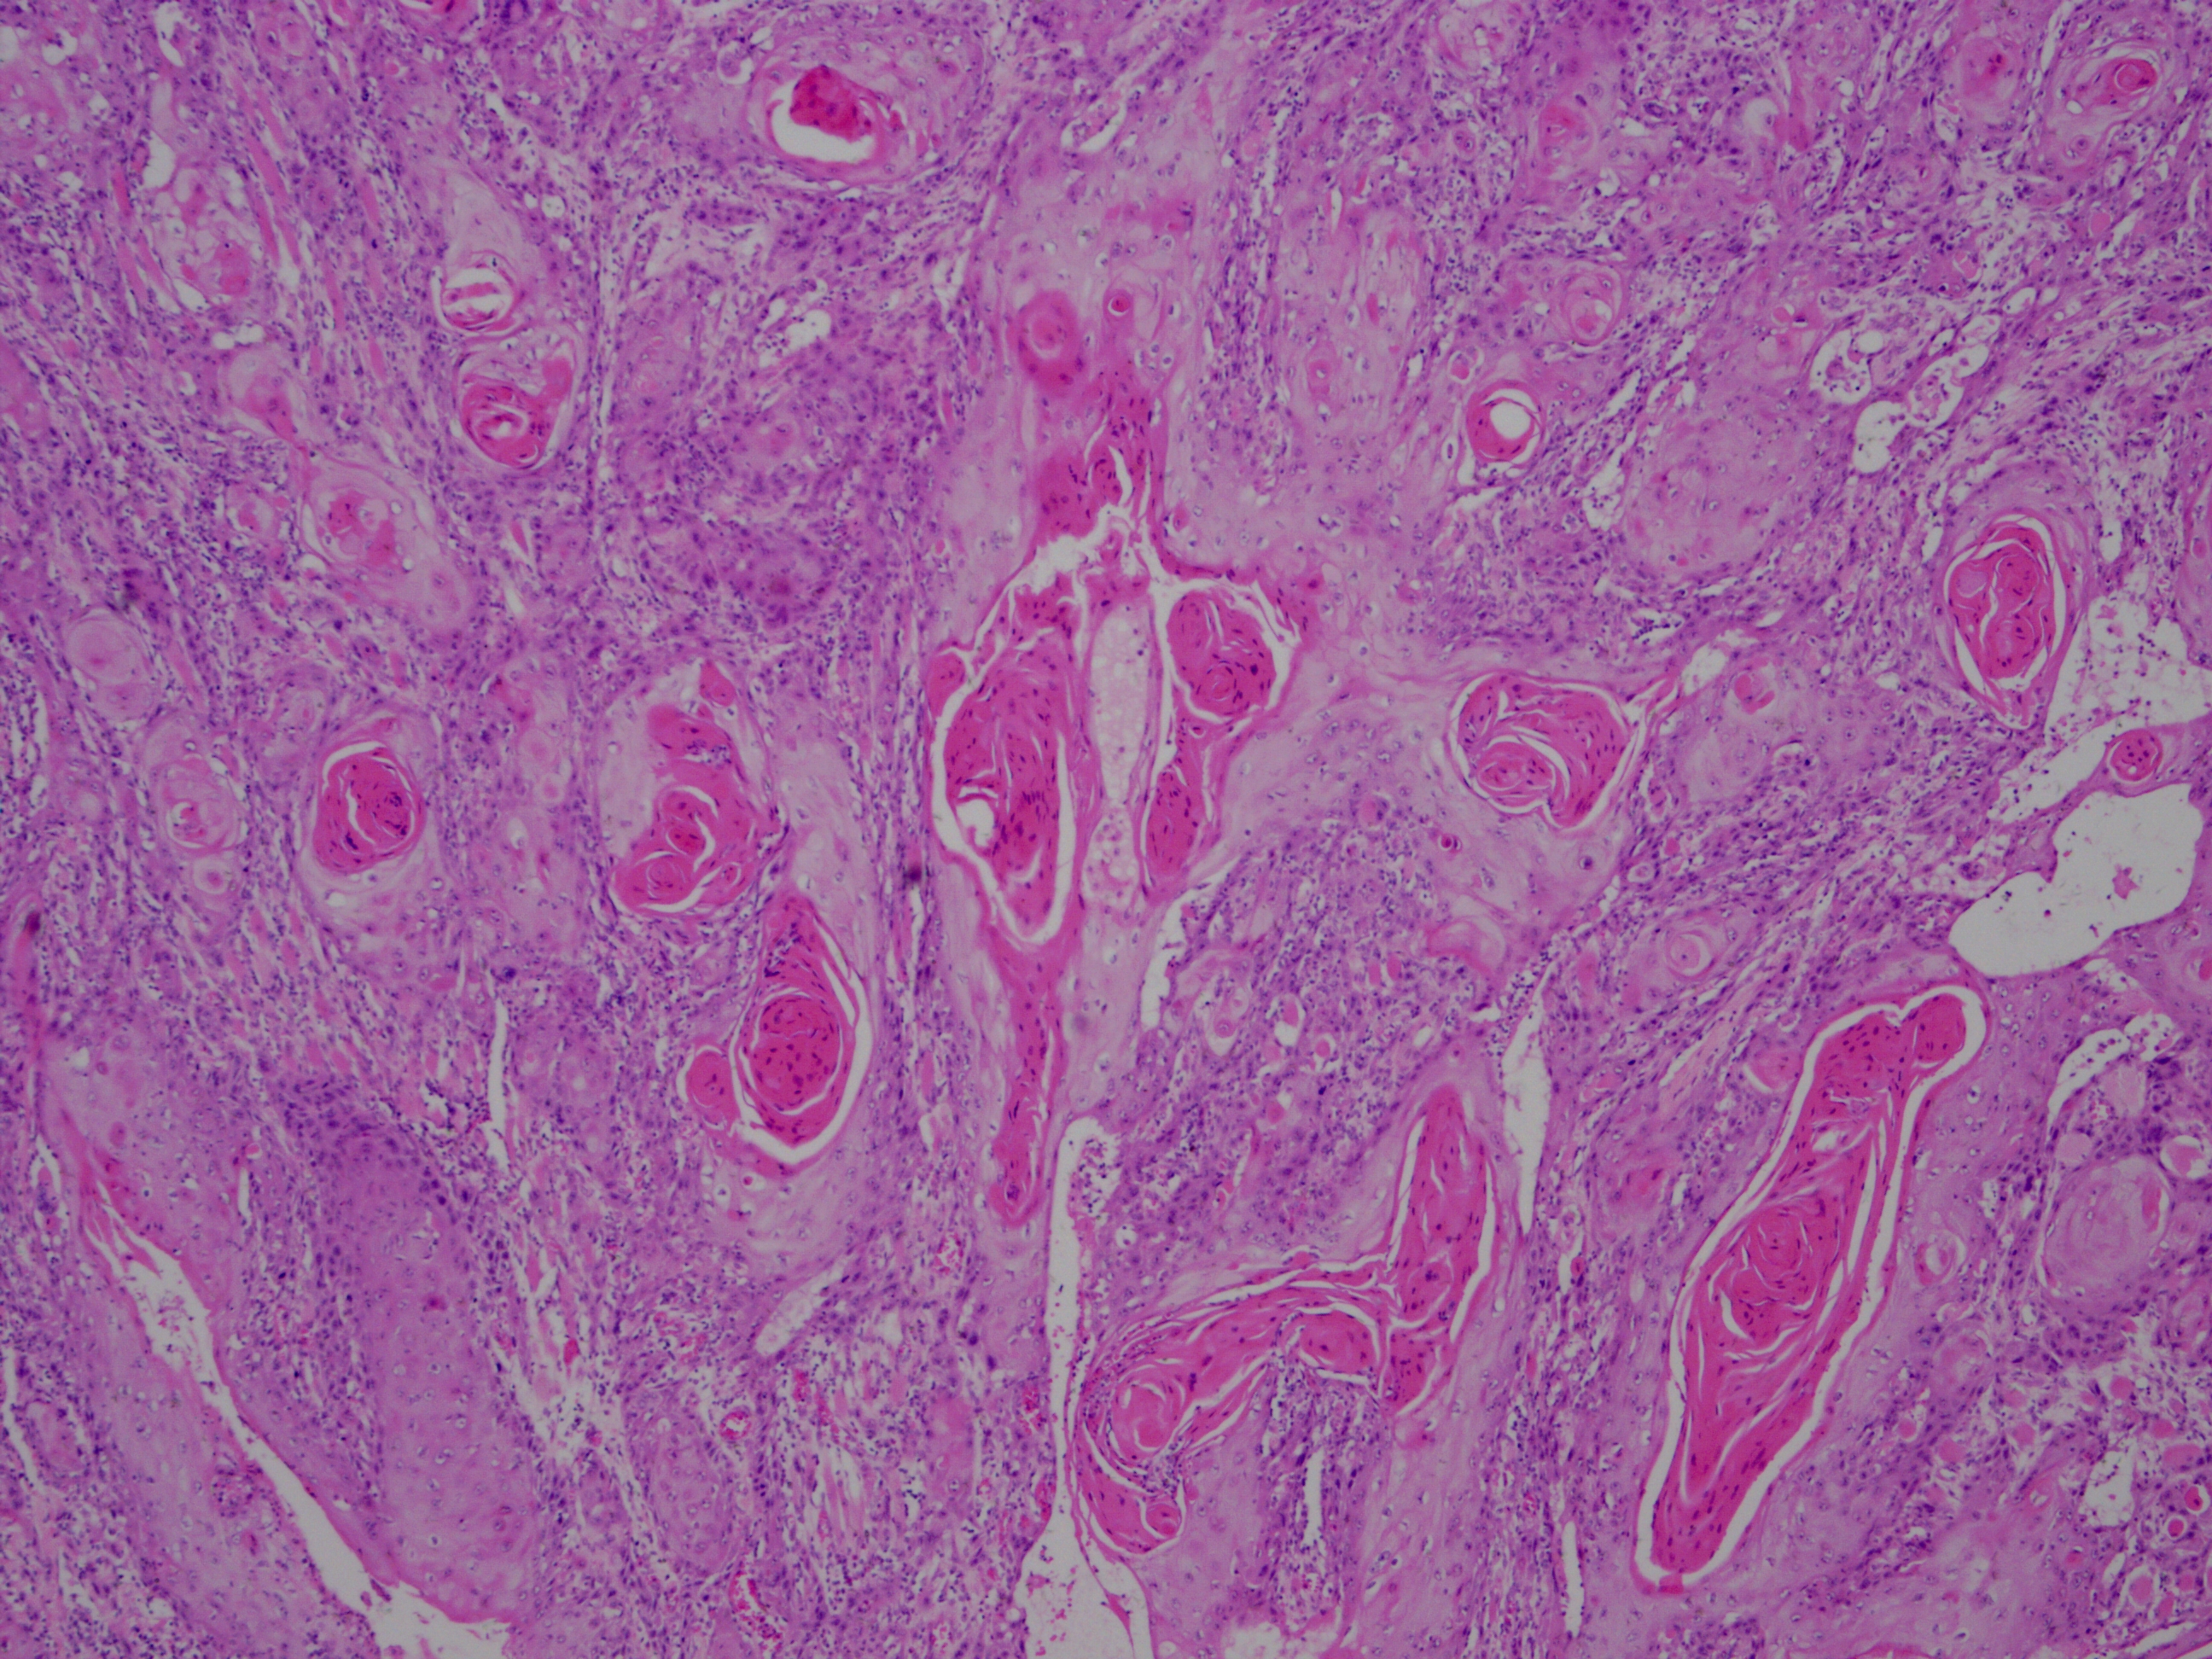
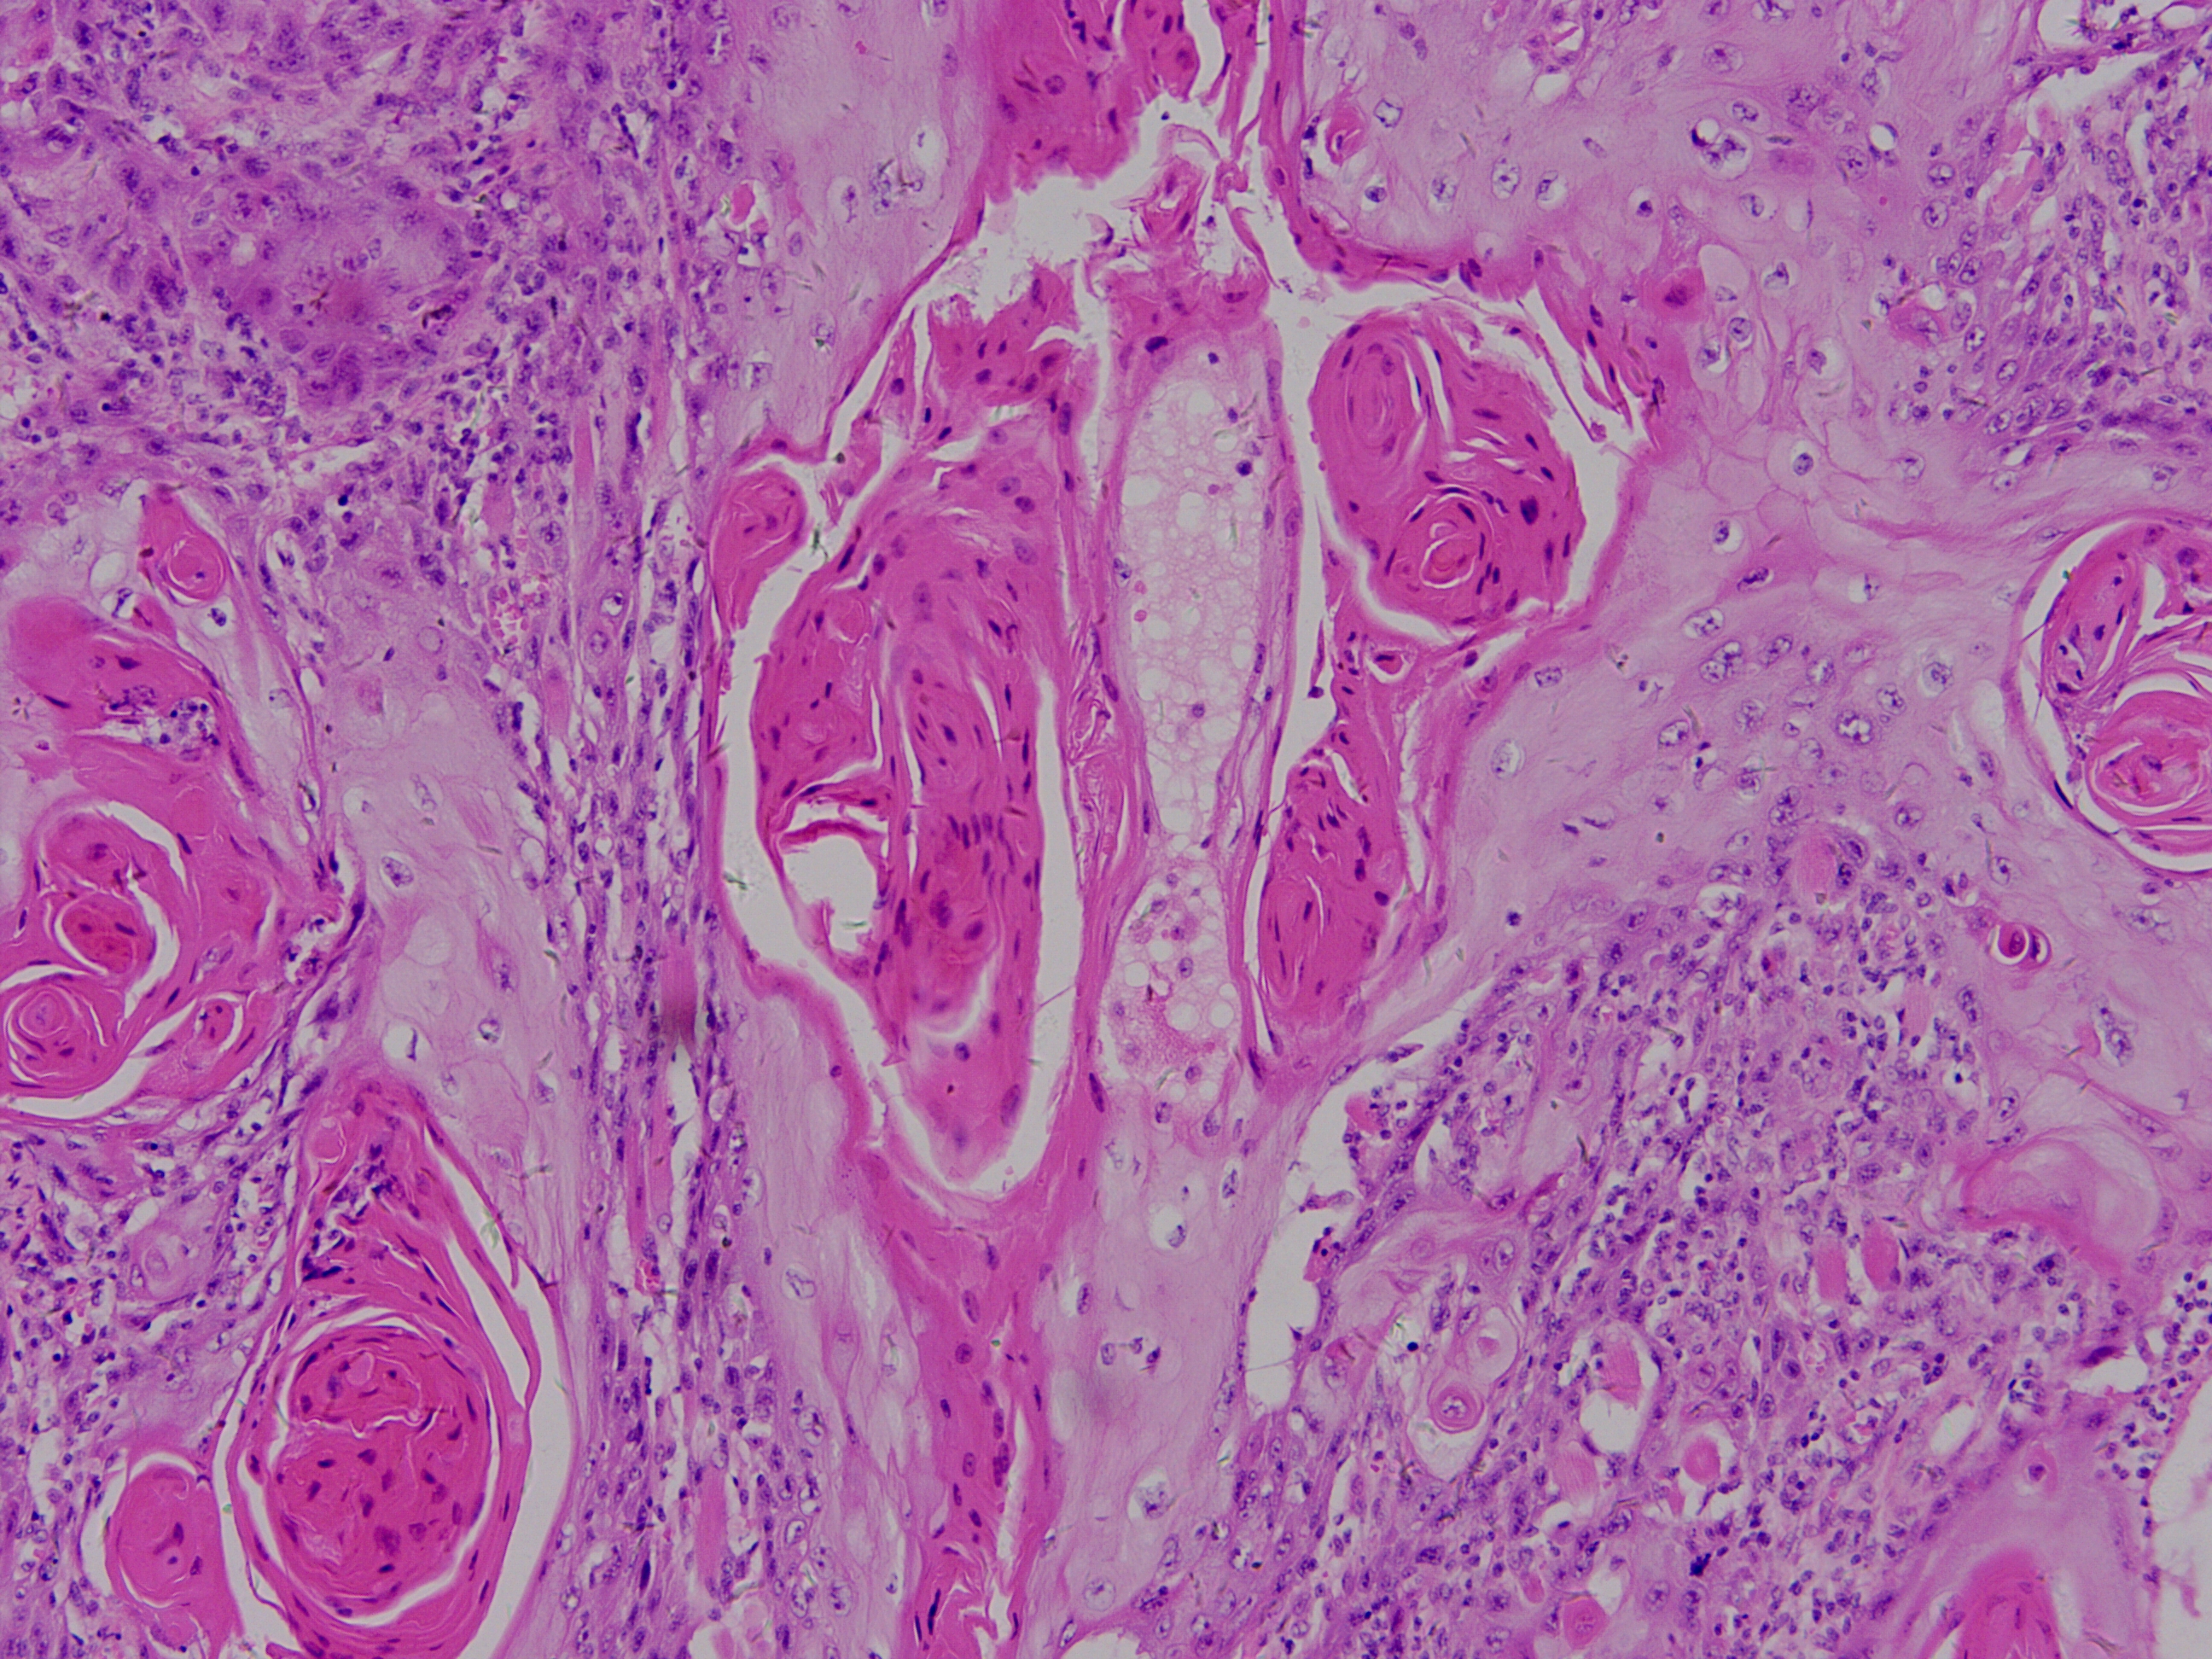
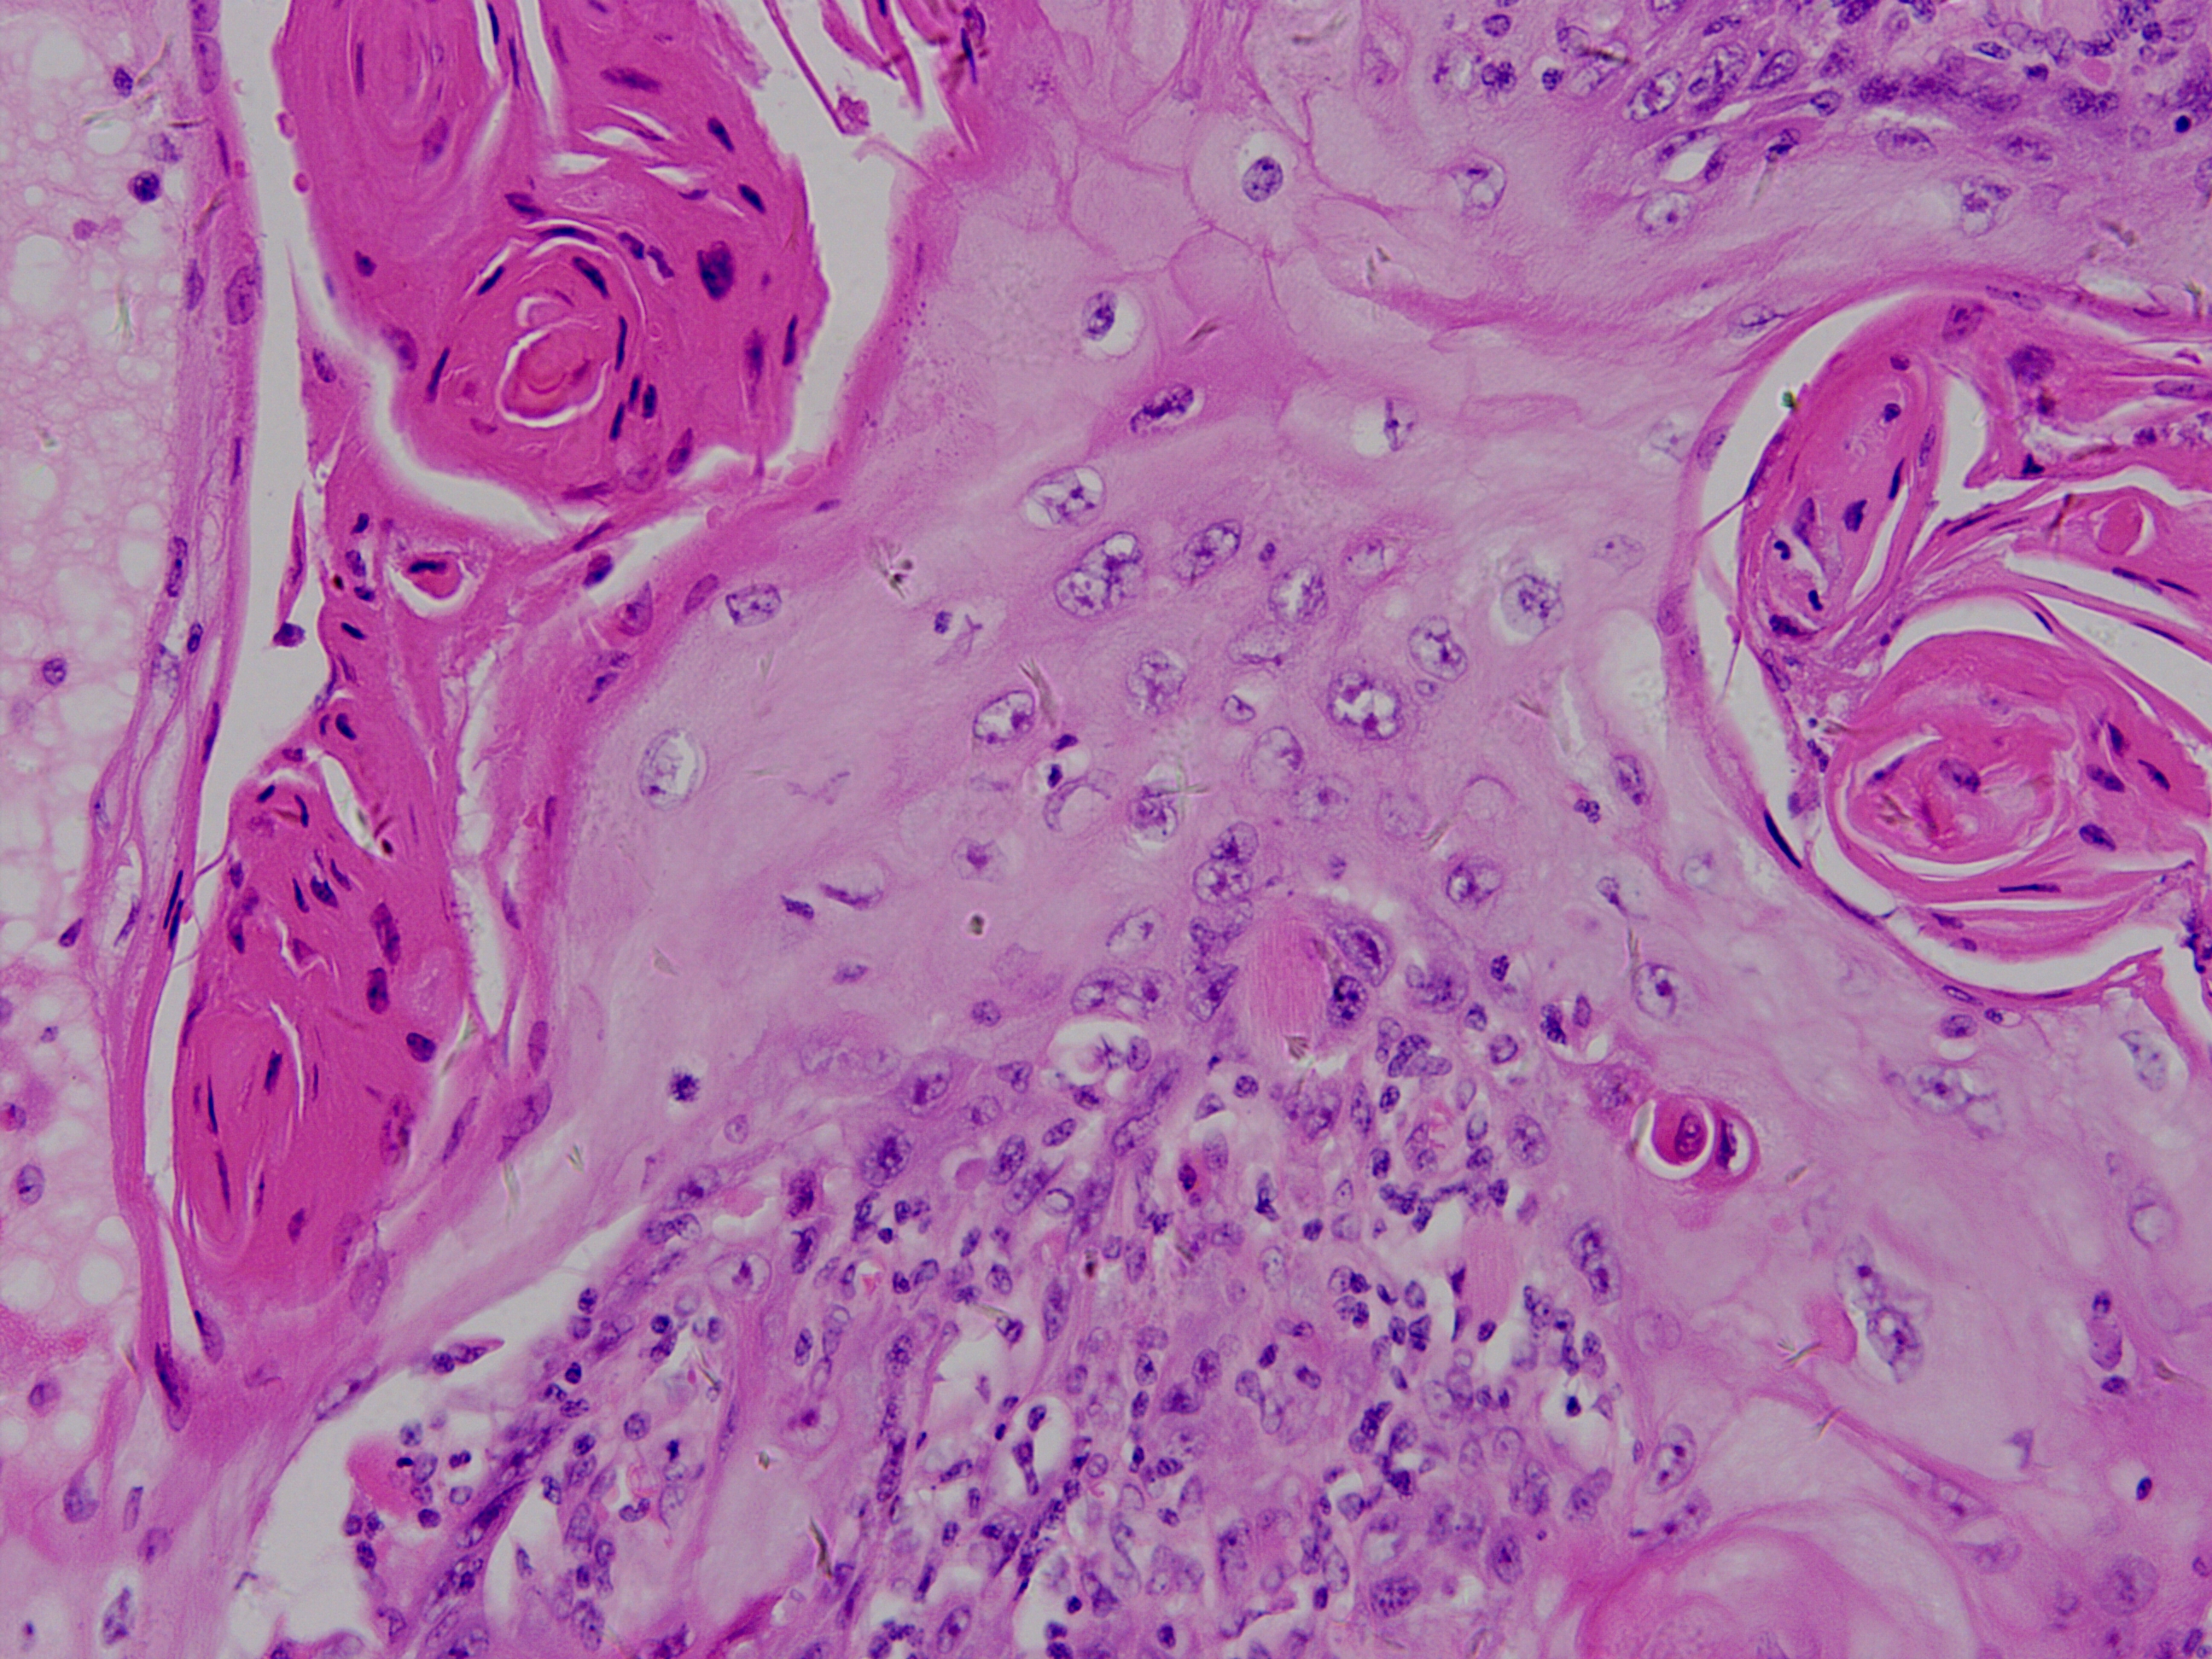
Paraffin section from the oropharynx or palate, H&E: three microscope photos from the core of the tumor with objectives of 4×, 10× and 20×, in that order.
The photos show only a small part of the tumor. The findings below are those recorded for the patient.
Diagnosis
Well differentiated squamous cell carcinoma.
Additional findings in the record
The record shows no intravascular tumor emboli, perineural invasion (PNI) or lymph node metastasis. The surgical margin was clear of tumor.